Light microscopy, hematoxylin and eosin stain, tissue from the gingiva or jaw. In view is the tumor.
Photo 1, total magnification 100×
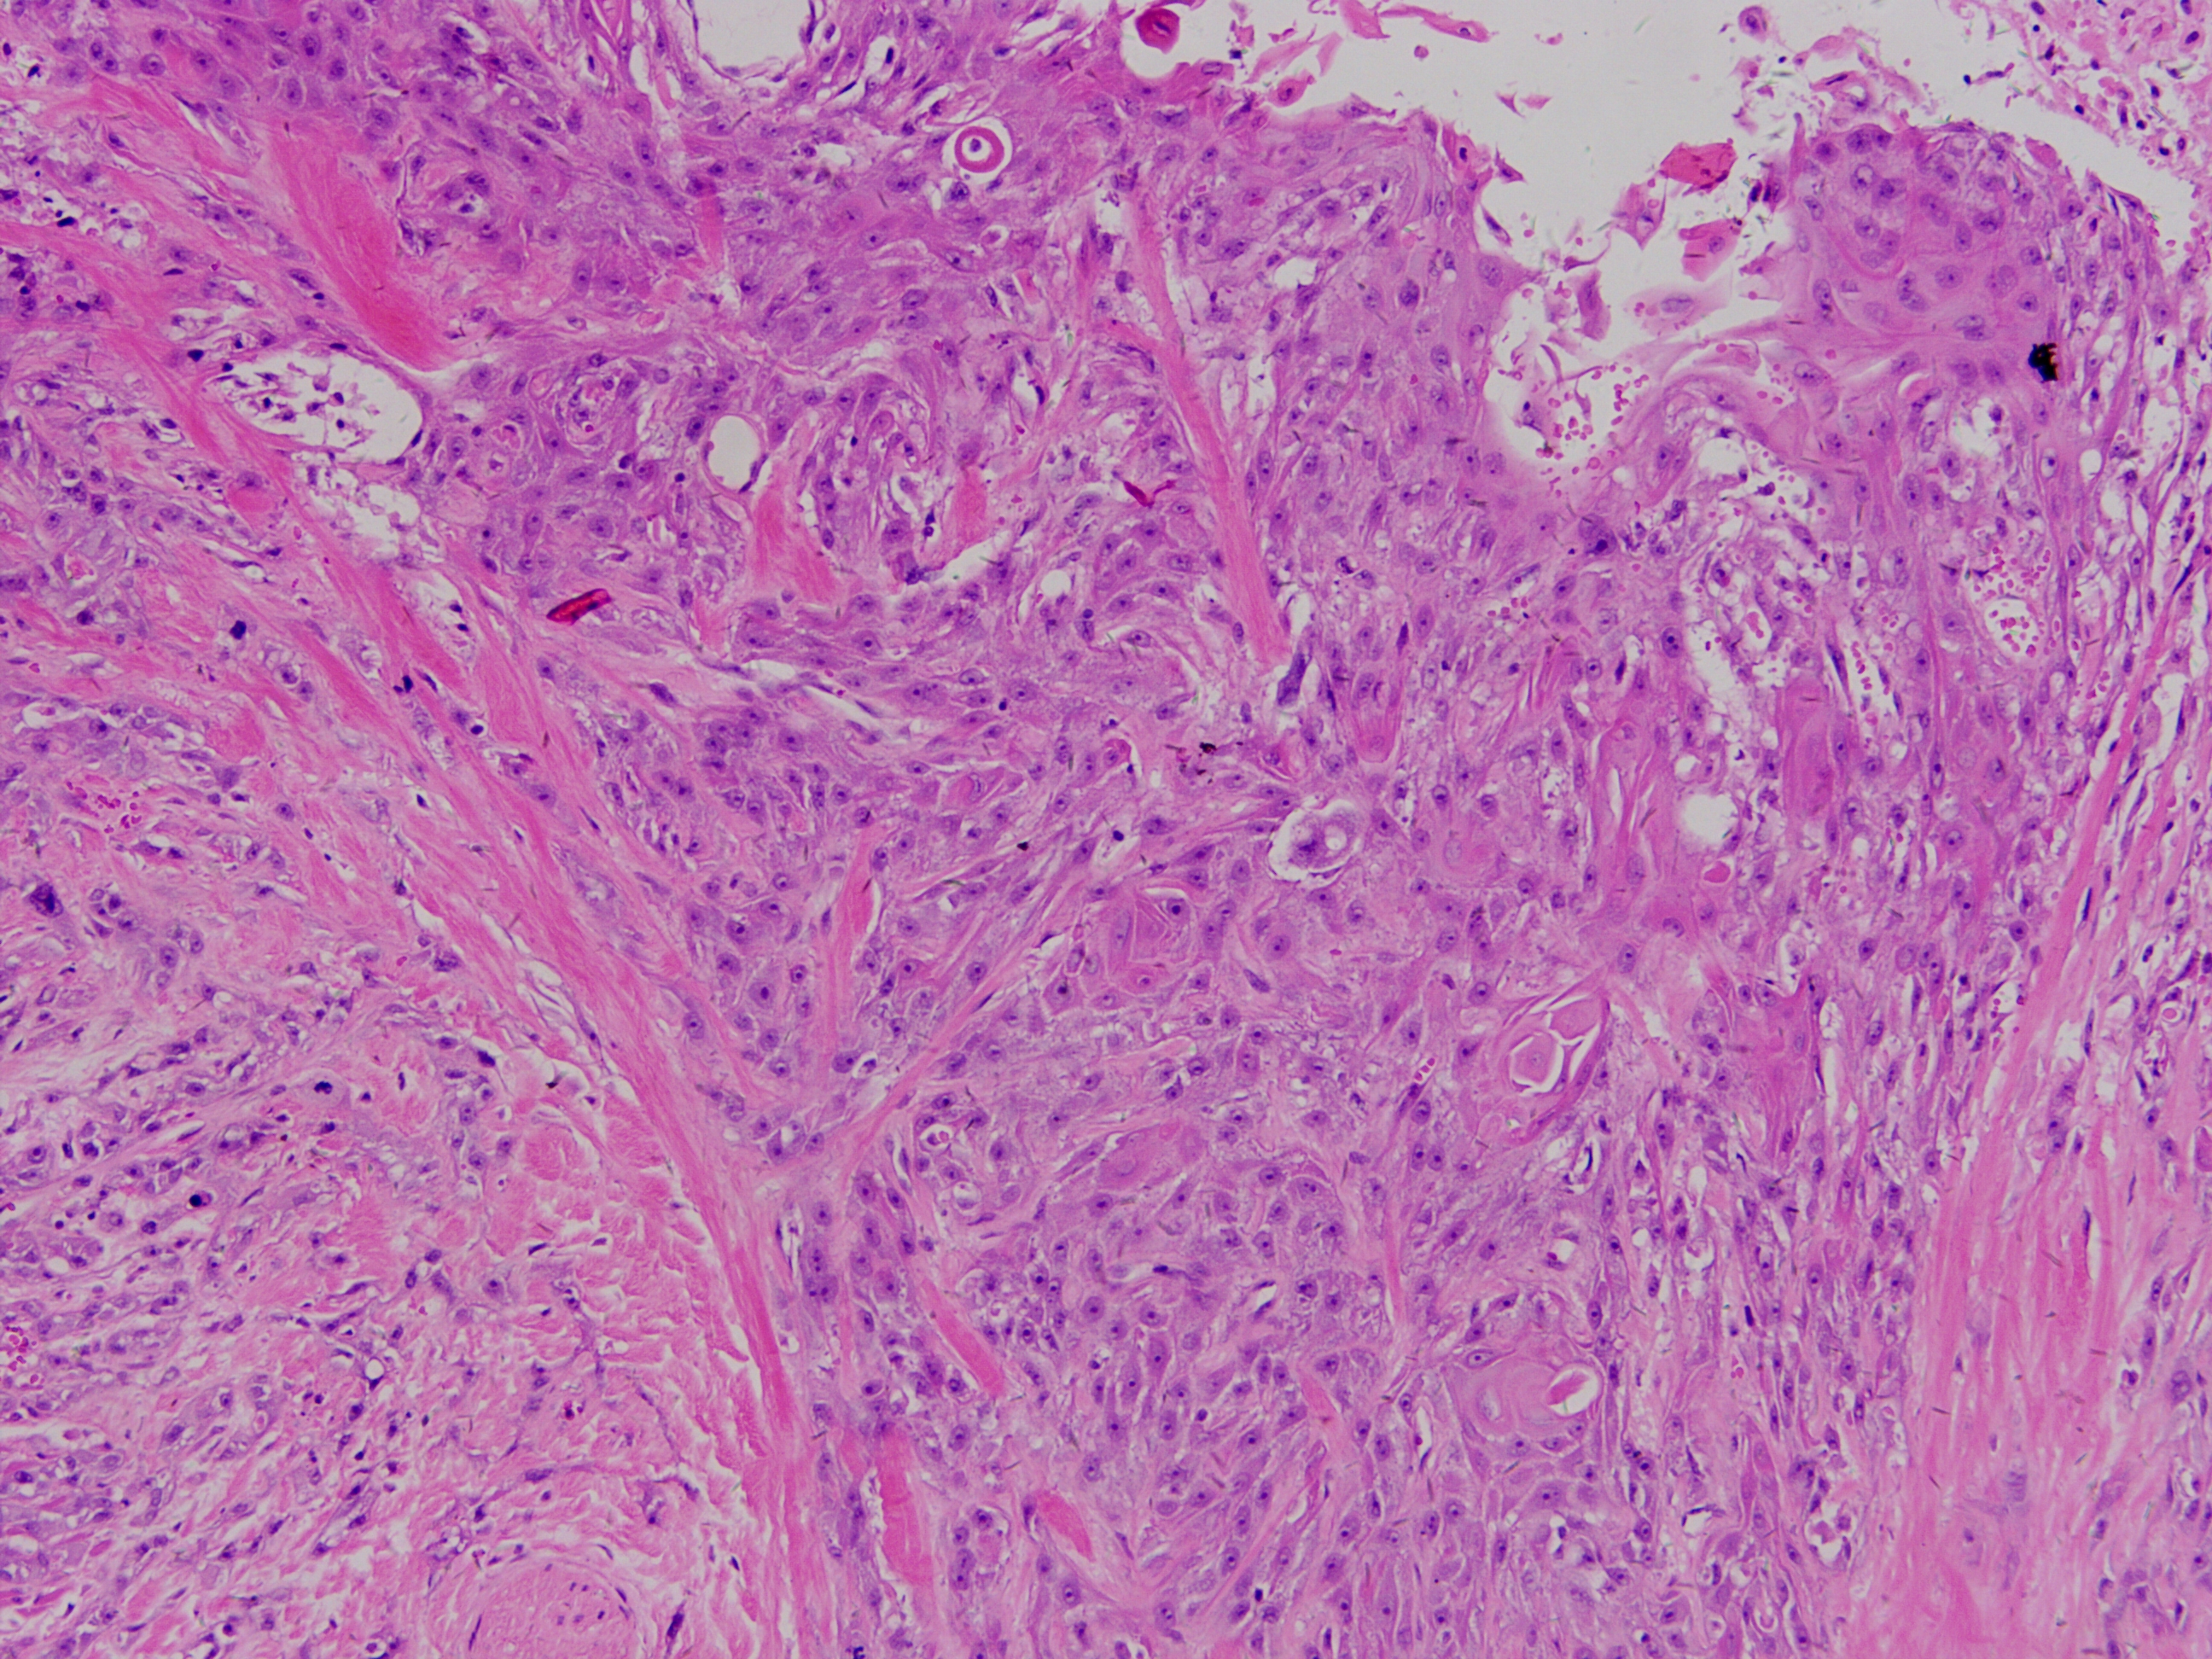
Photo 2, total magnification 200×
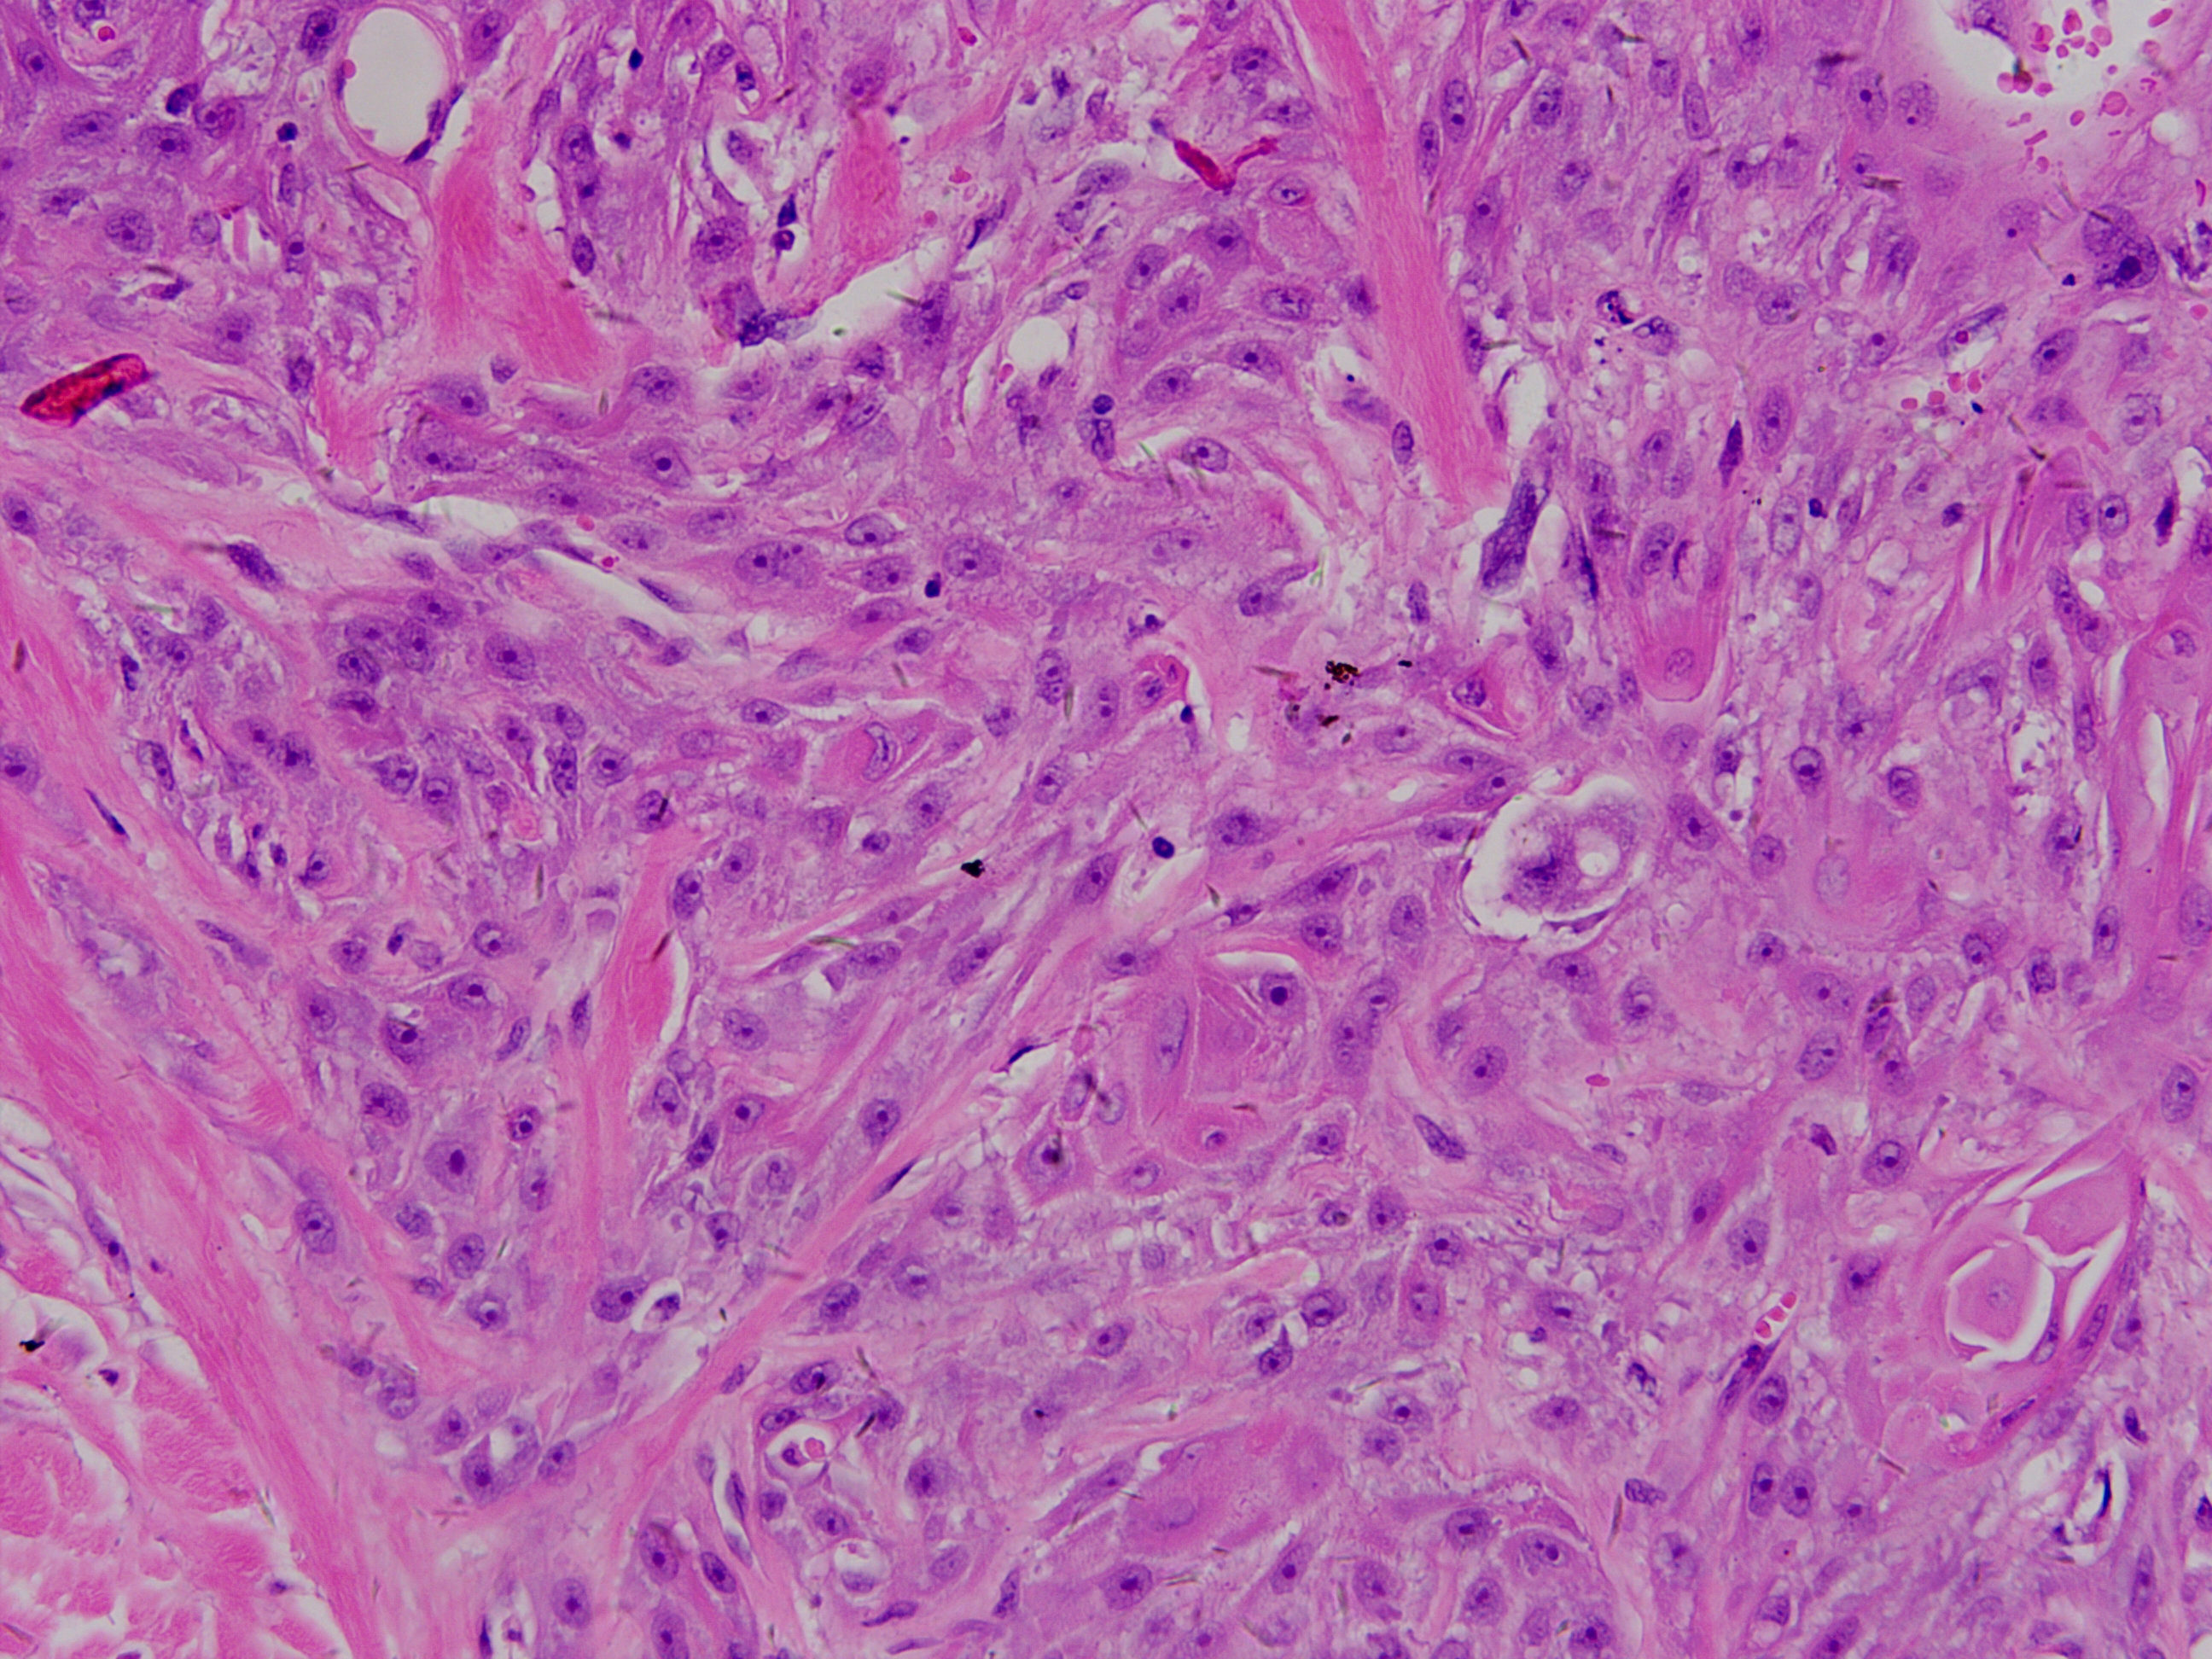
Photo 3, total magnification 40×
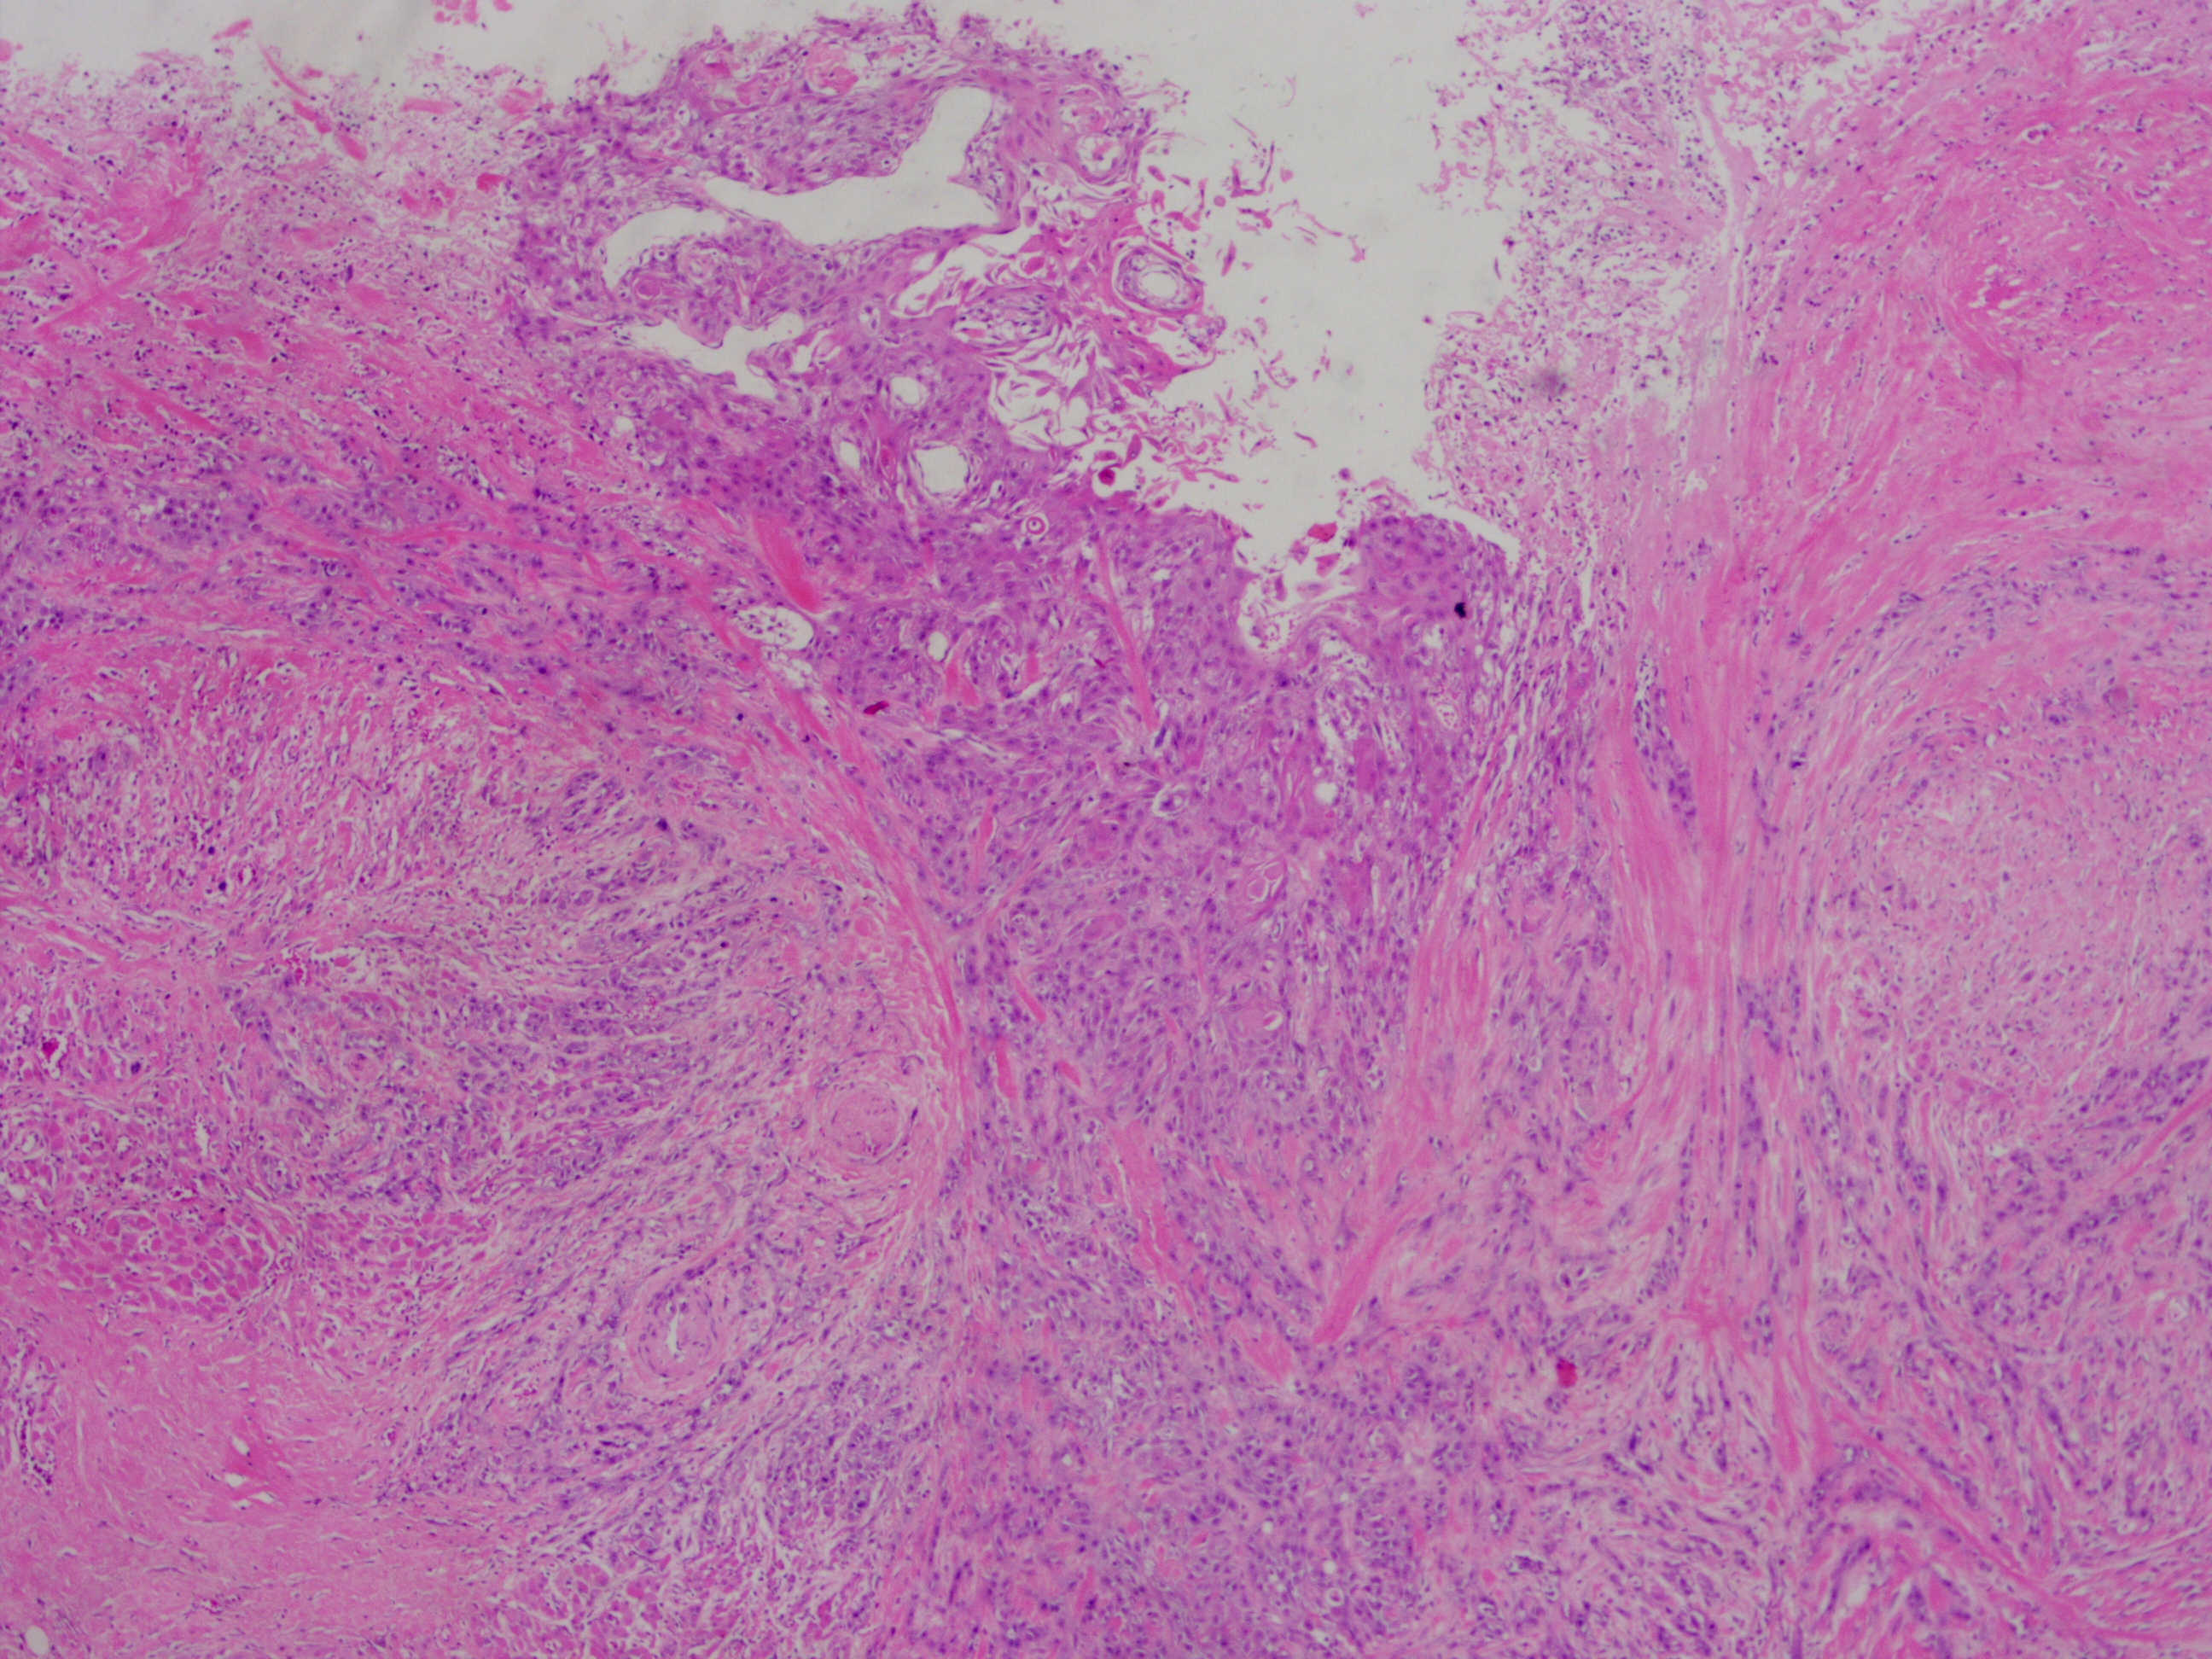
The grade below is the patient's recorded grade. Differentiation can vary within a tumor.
The diagnosis is squamous cell carcinoma (SCC), poorly differentiated.